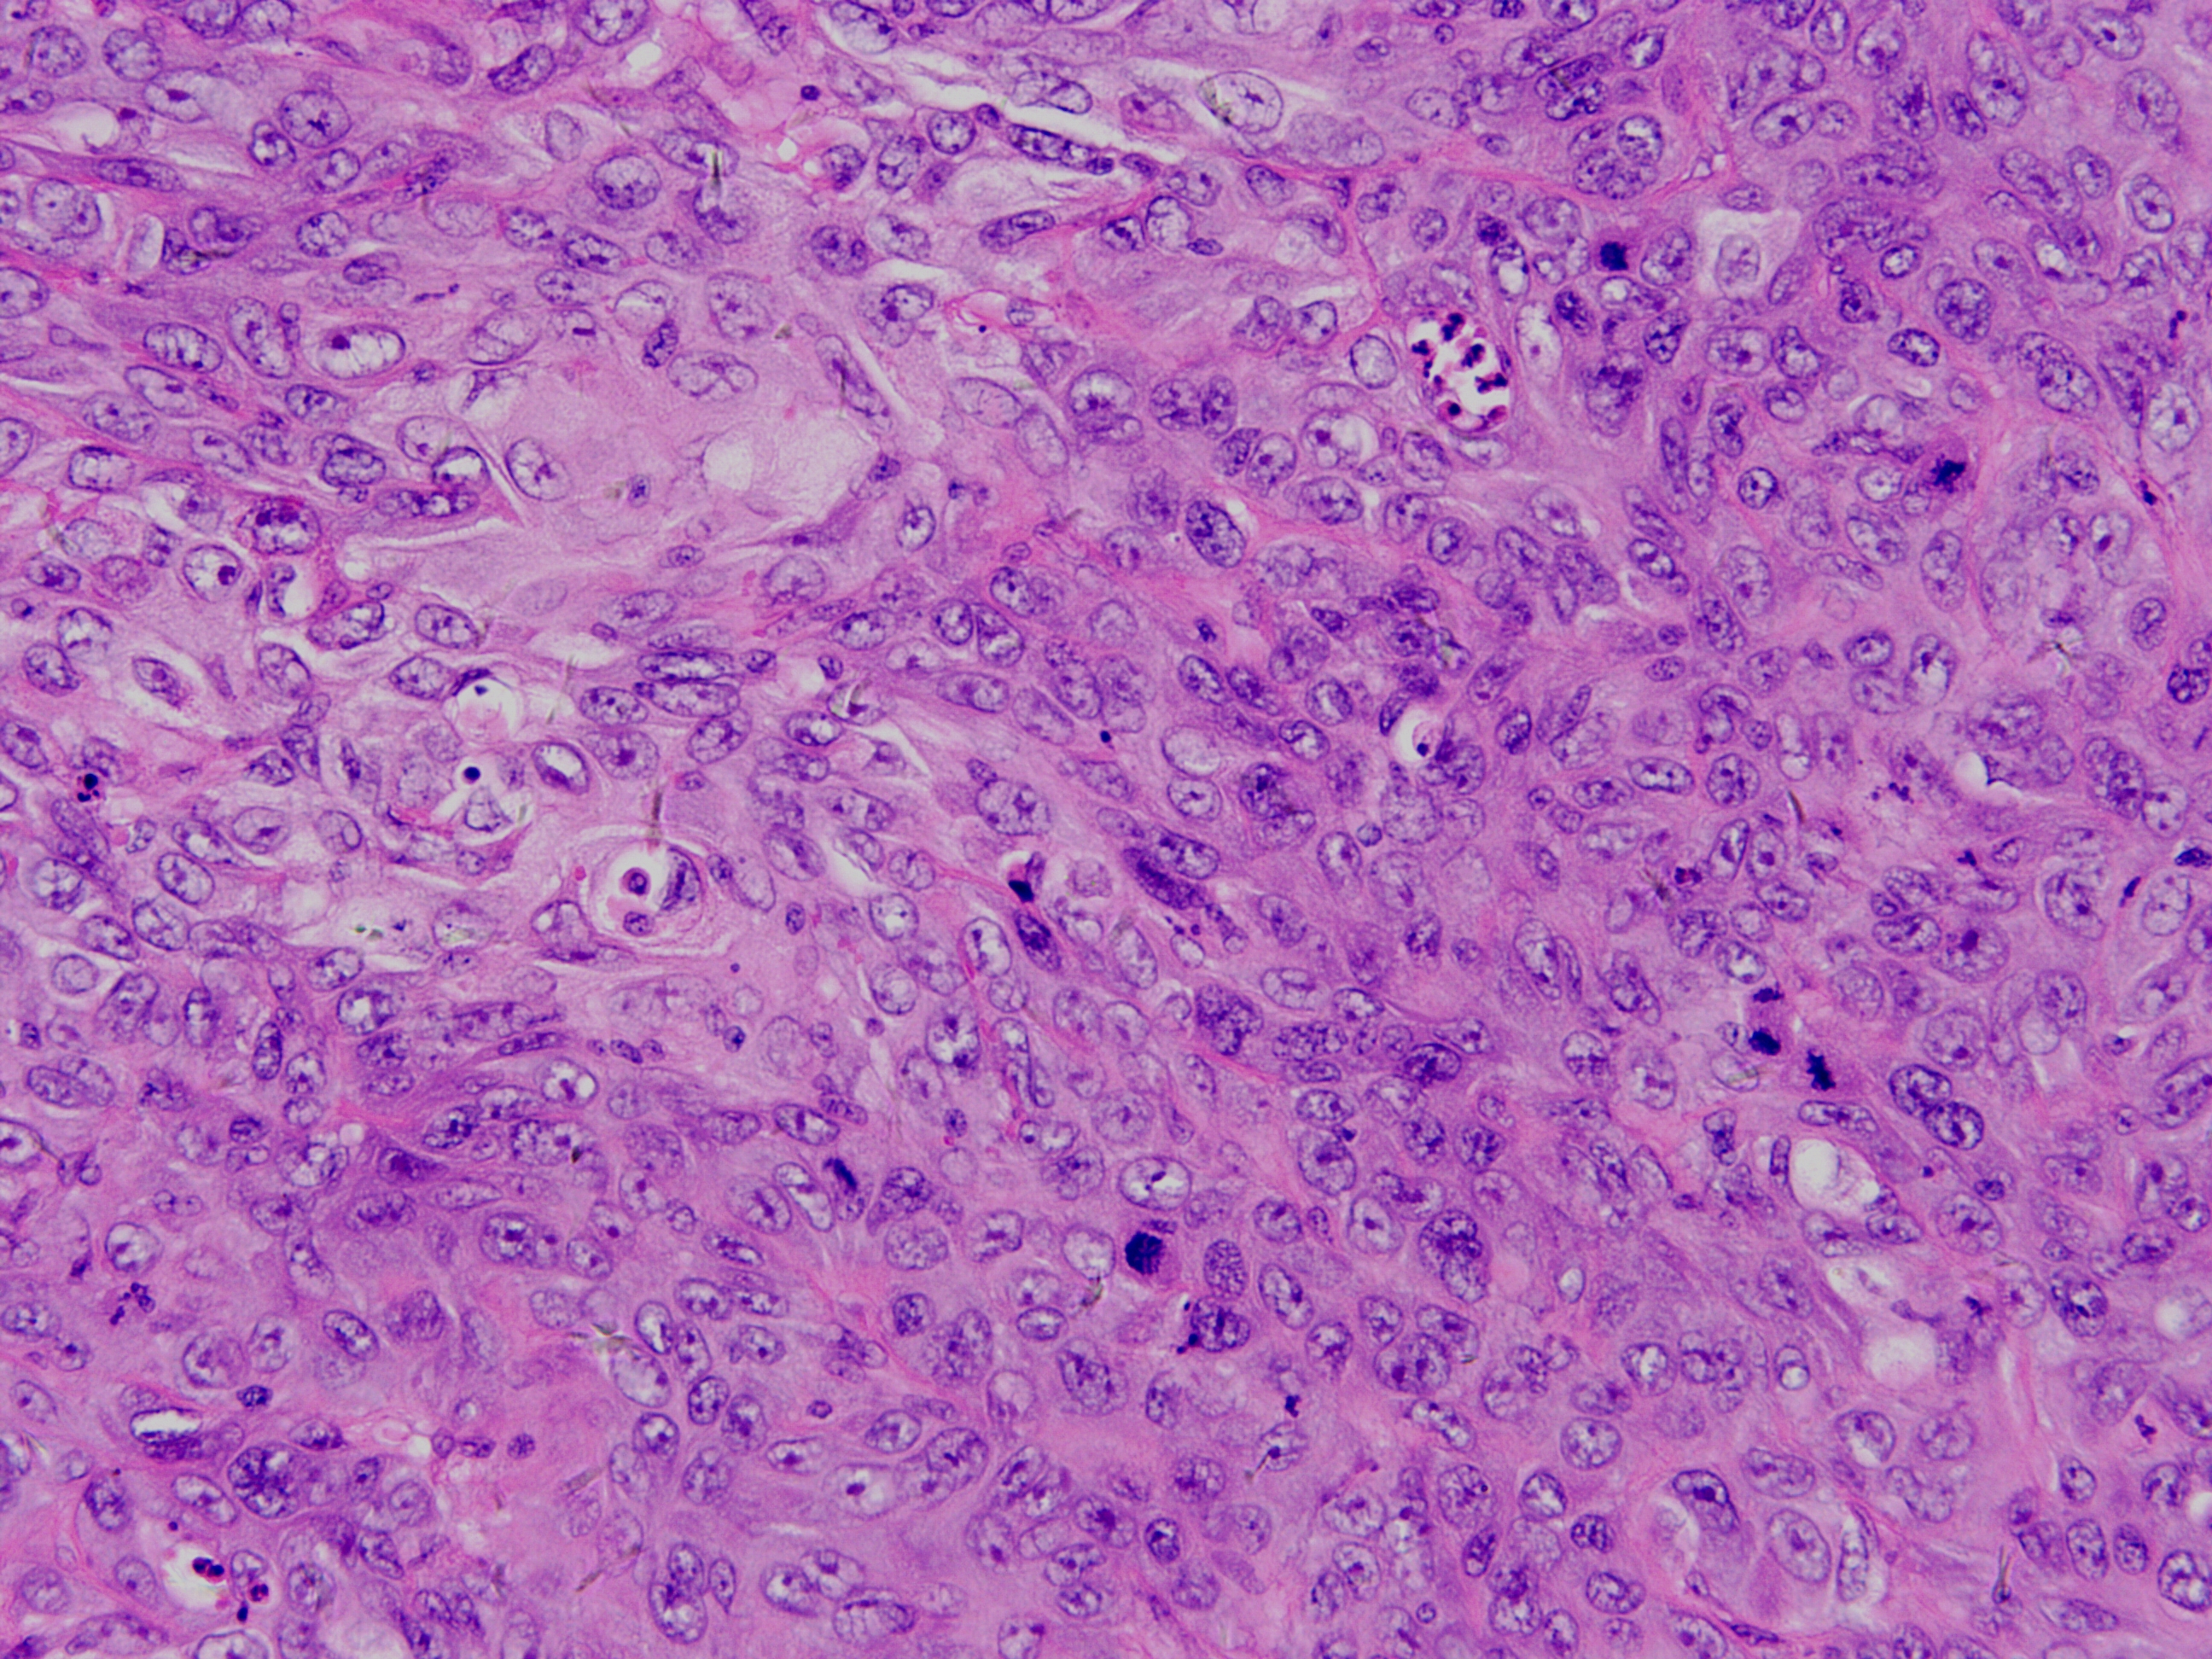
(H&E, original magnification ×200)
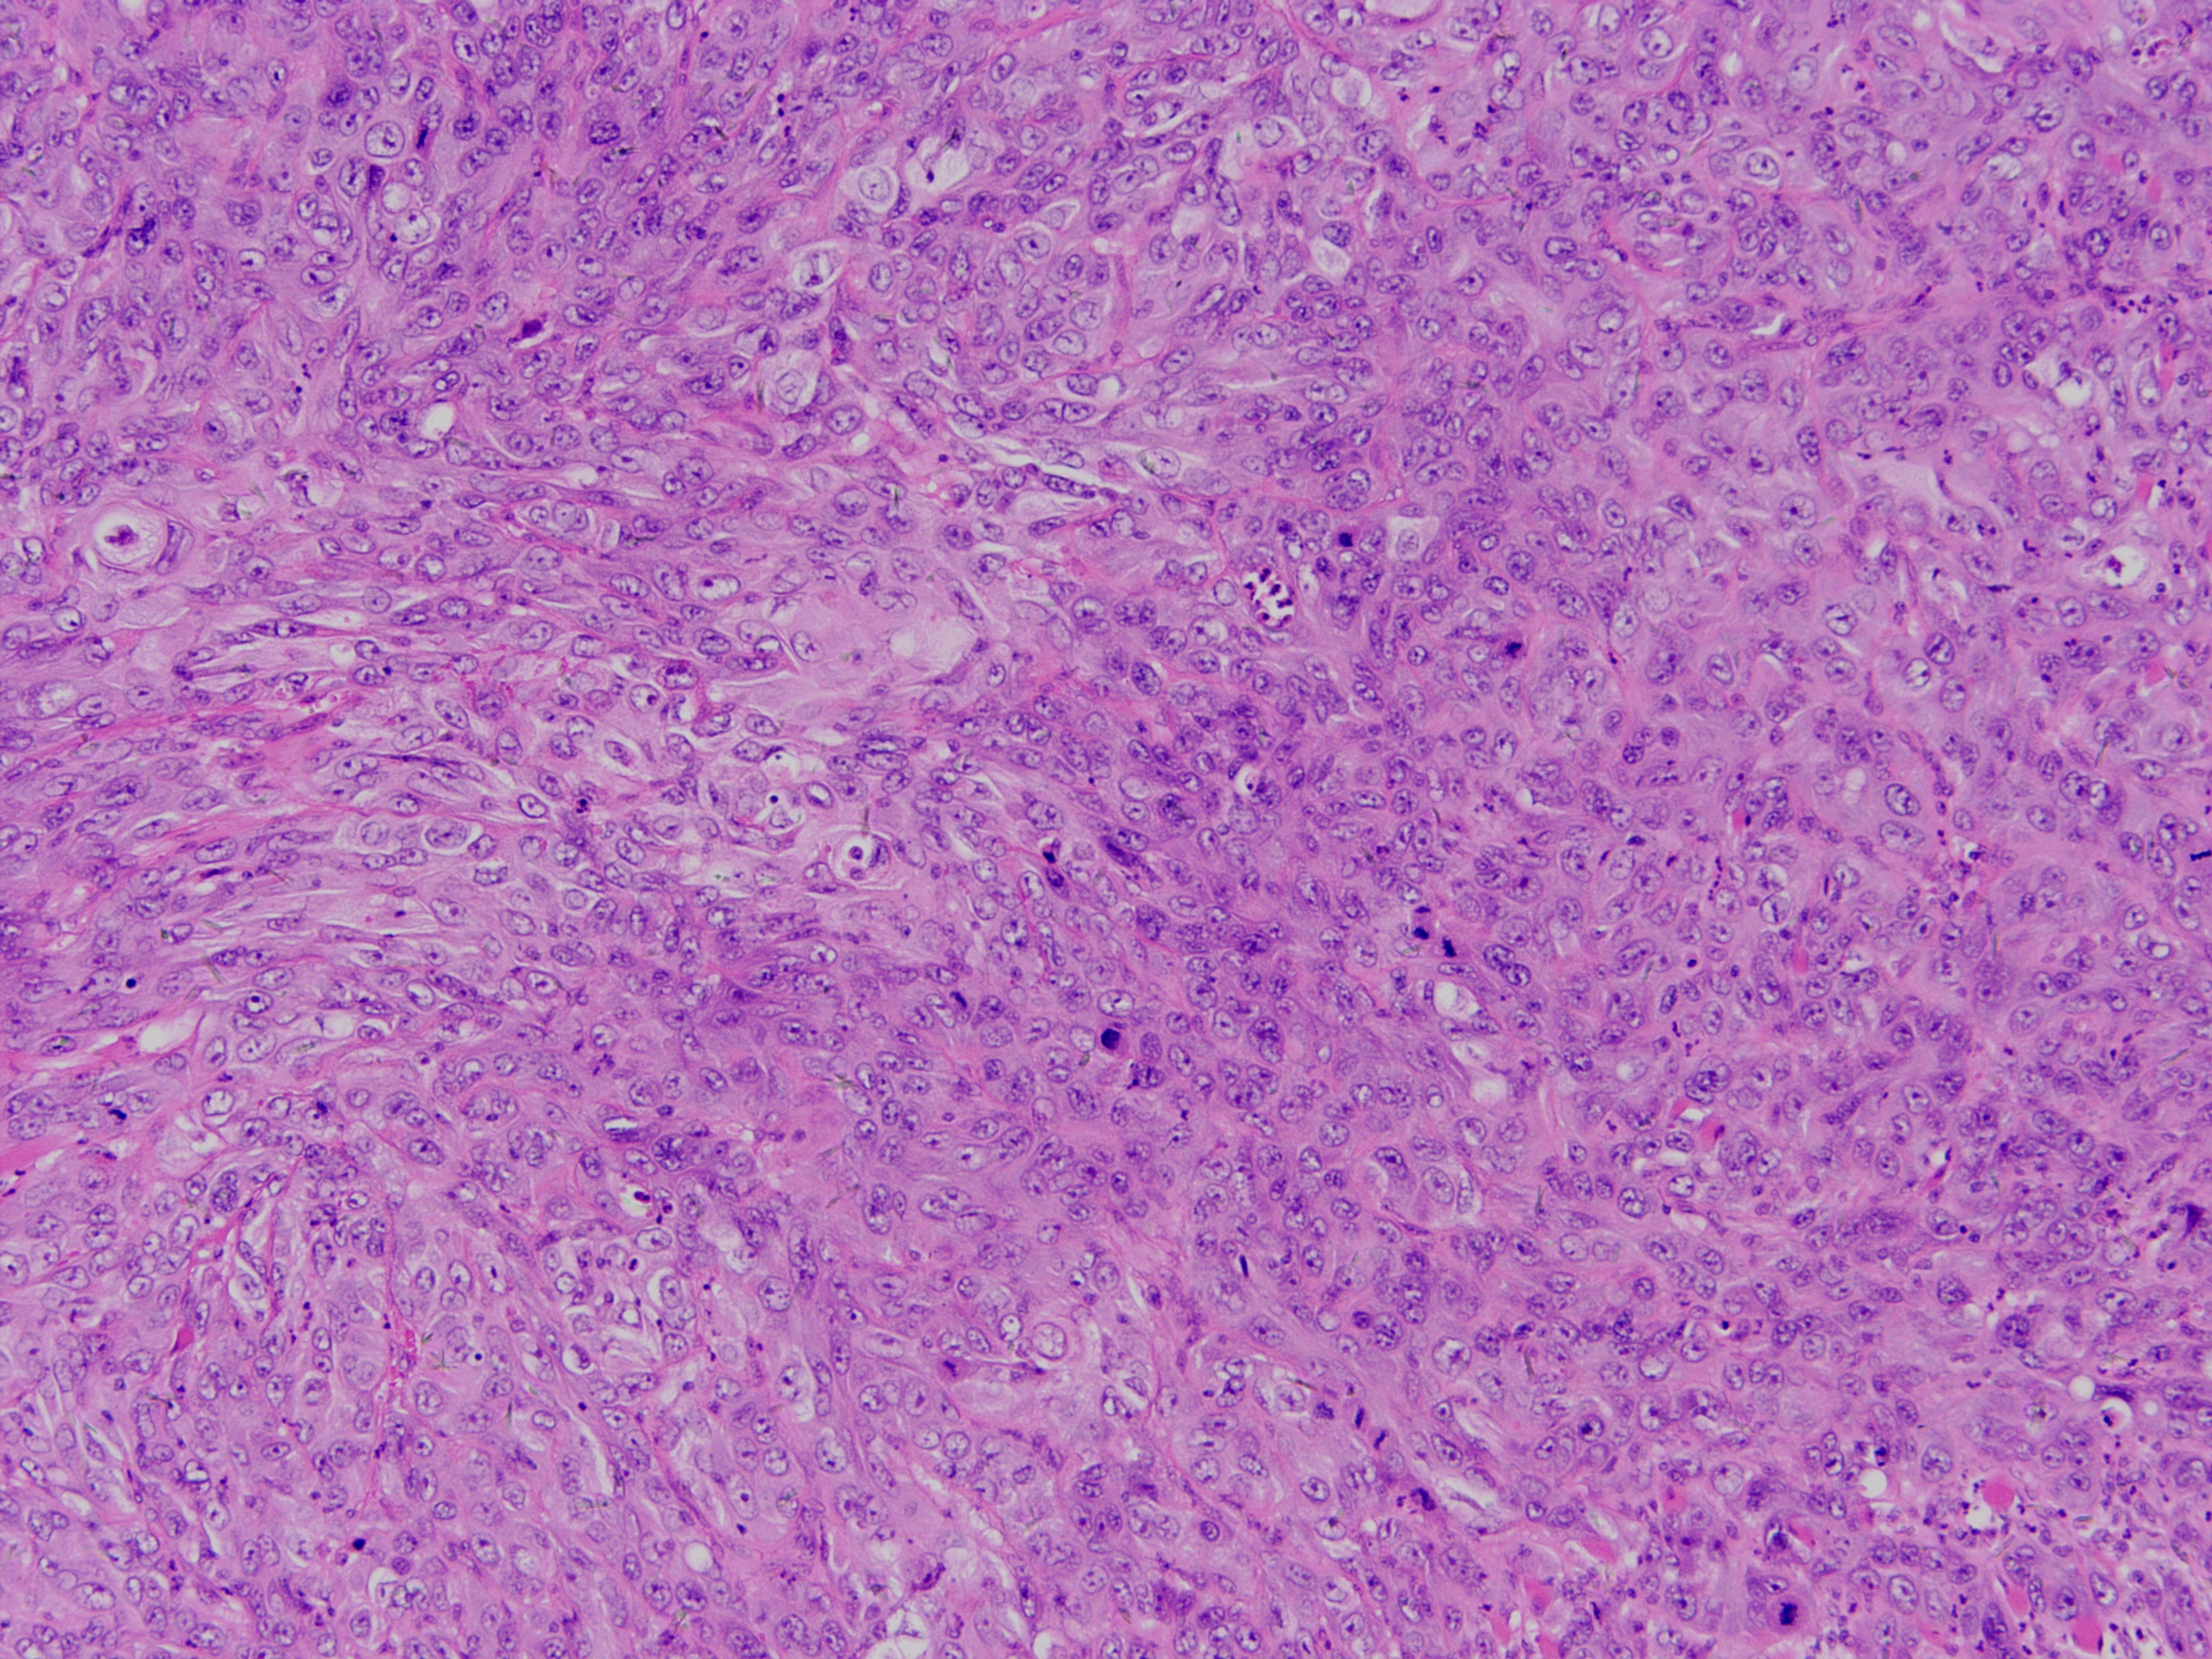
(H&E, original magnification ×100)
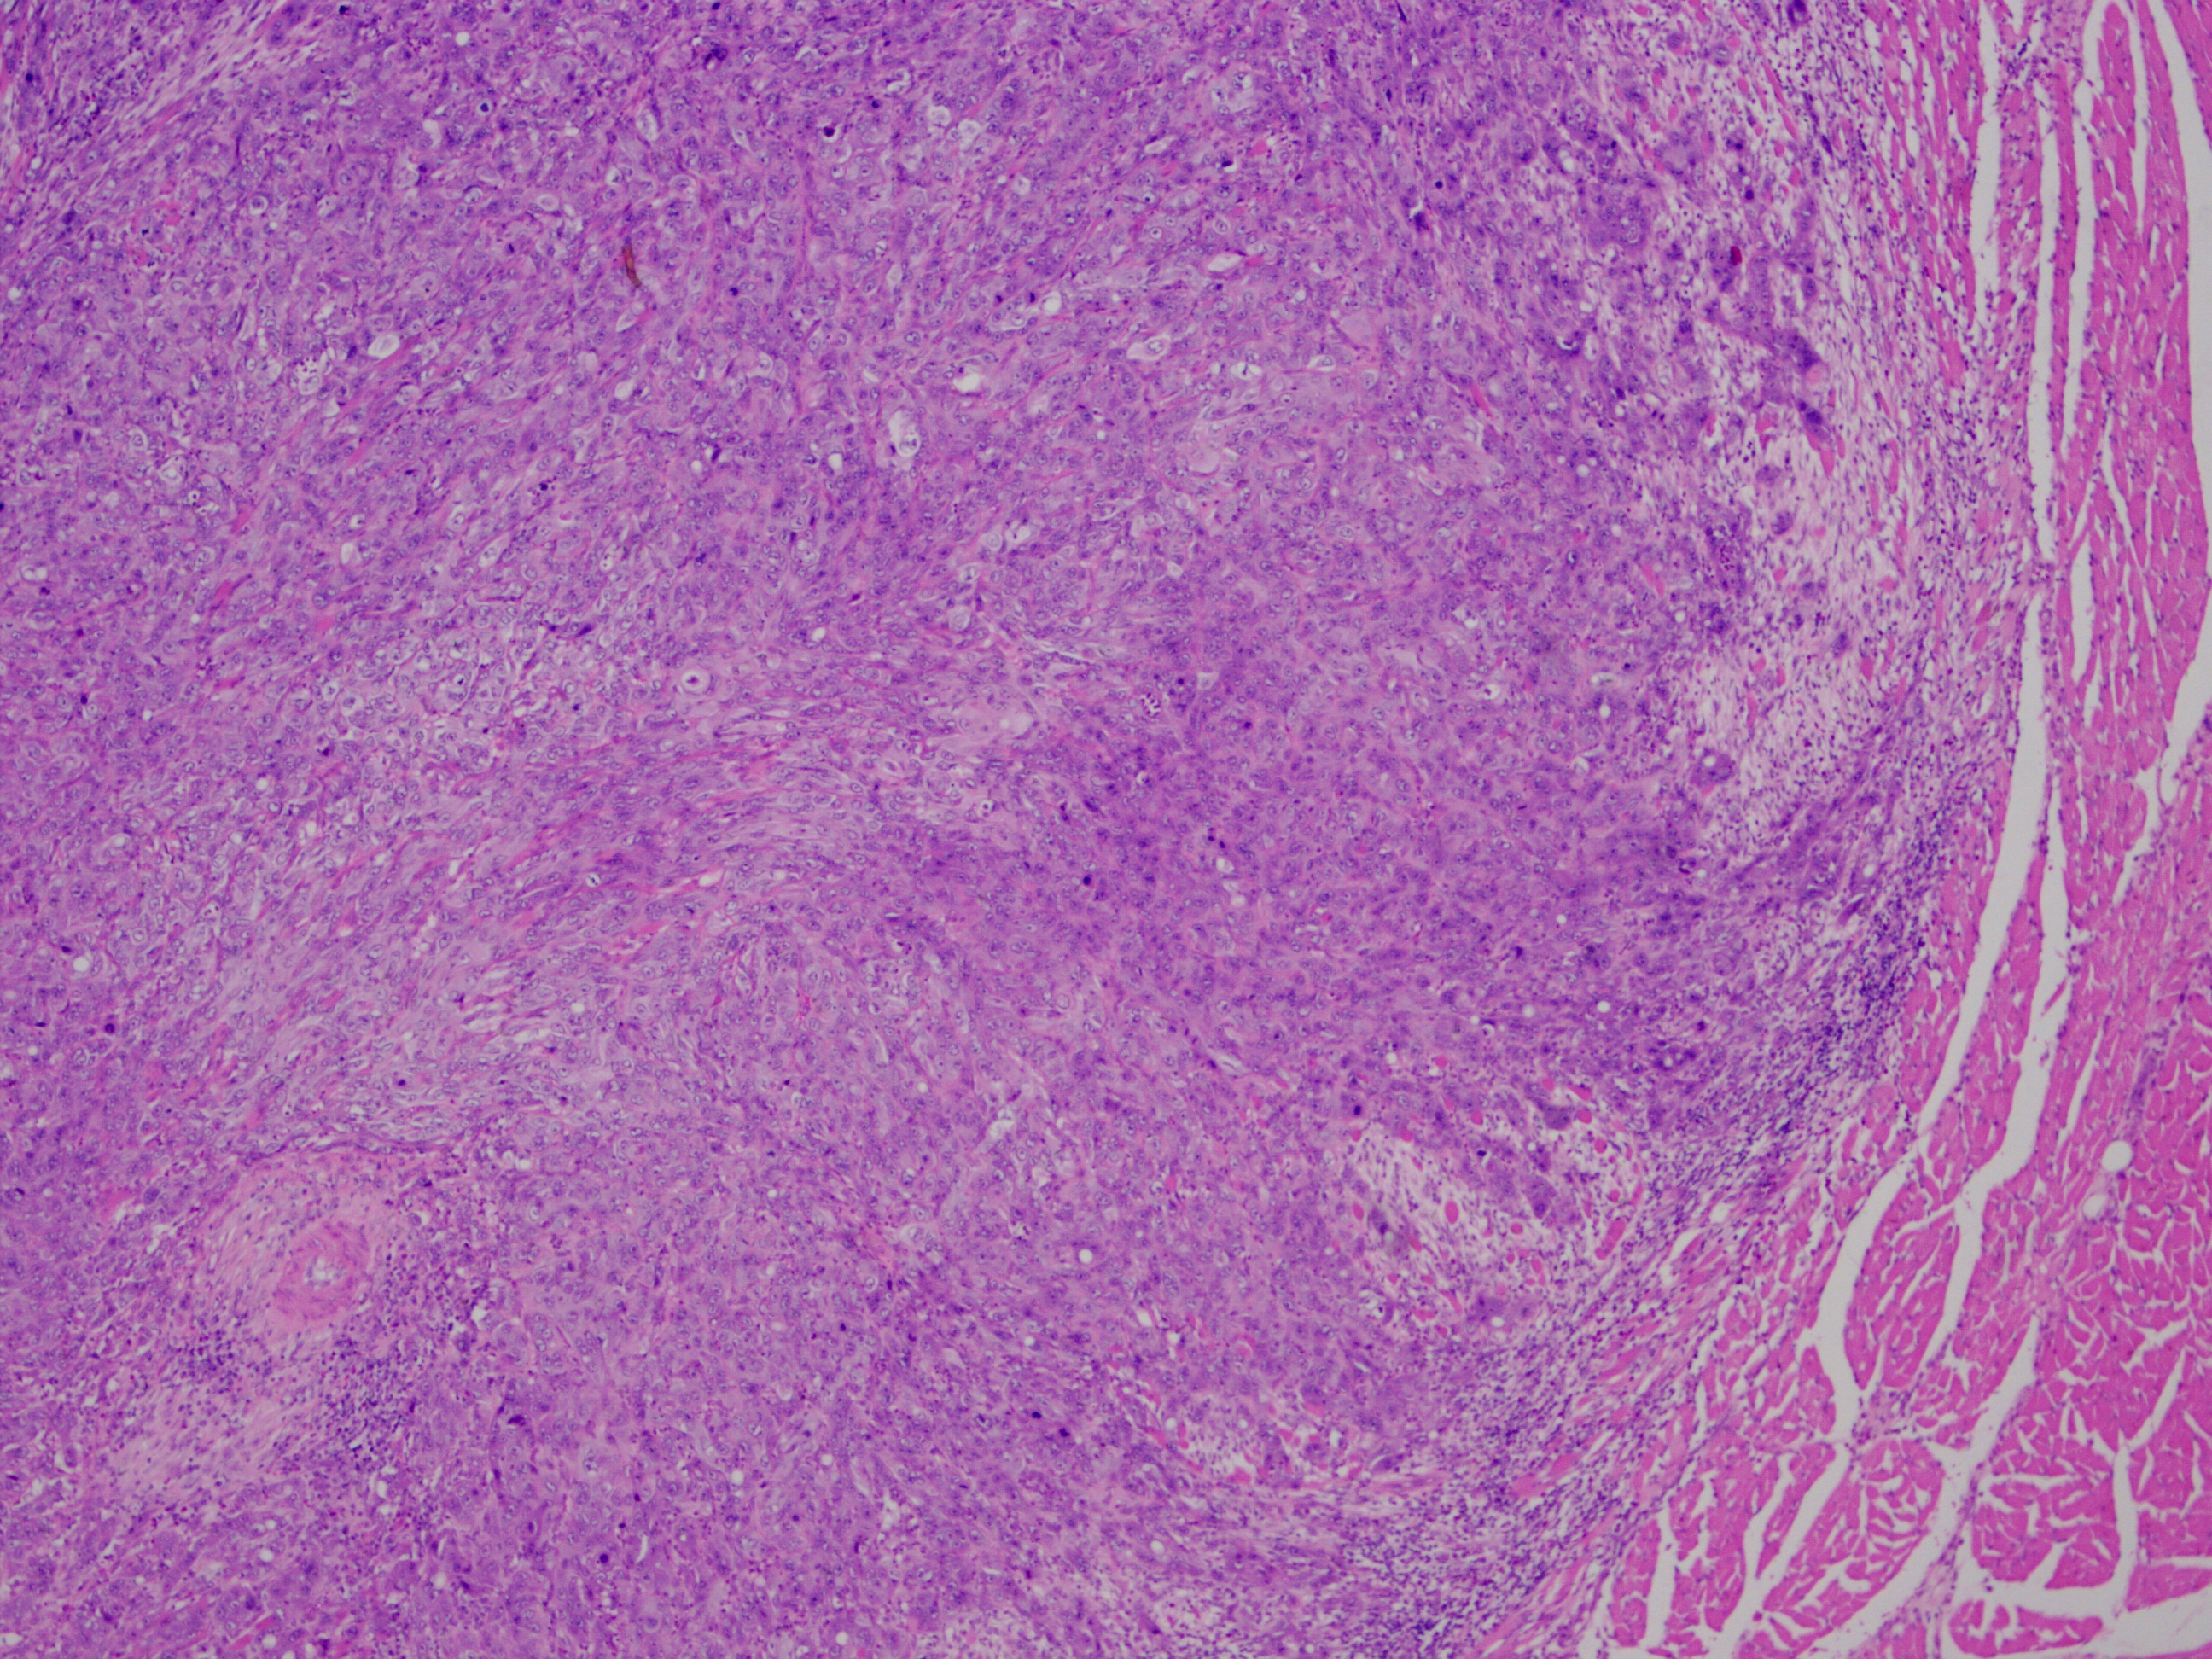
(H&E, original magnification ×40)
Histology of a lesion of the tongue (H&E). The pathologist photographed the tumor core.
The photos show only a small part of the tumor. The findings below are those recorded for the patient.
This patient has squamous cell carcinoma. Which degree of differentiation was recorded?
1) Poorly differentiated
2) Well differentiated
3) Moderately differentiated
Moderately differentiated (option 3).
The record notes perineural invasion (PNI). No evidence of vascular invasion or lymph node metastasis is recorded. The record gives the surgical margin as negative.